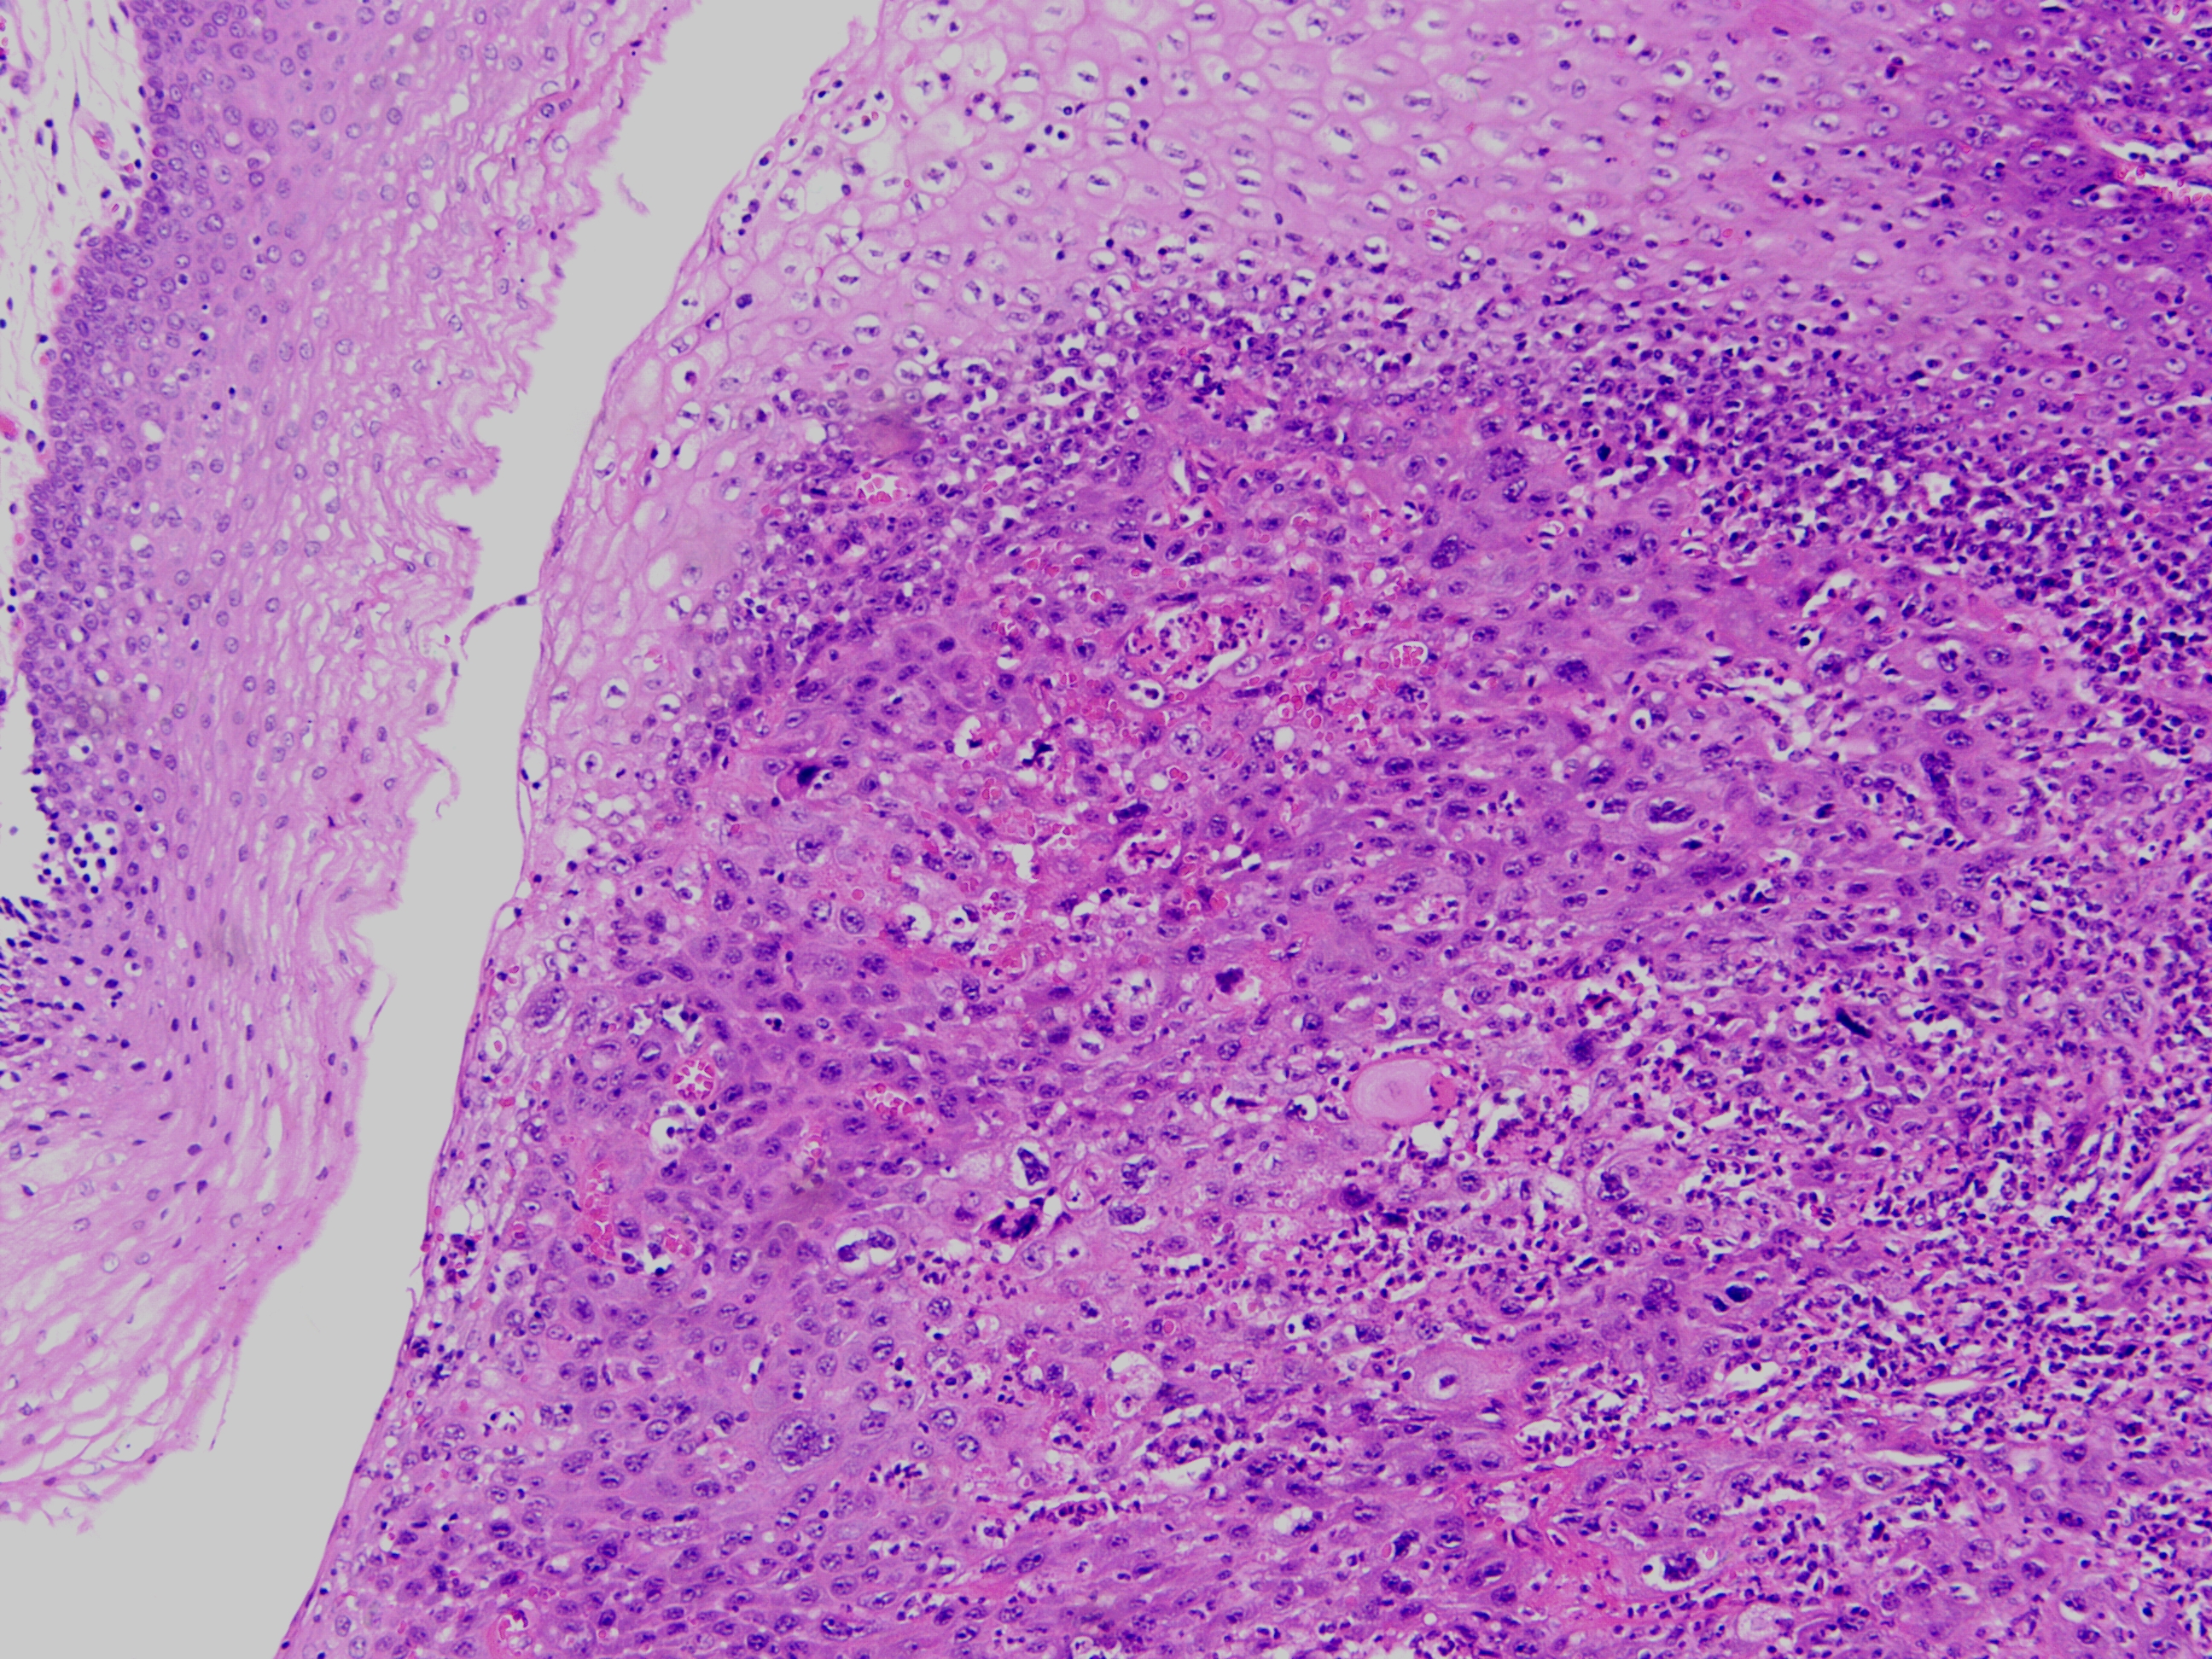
Image 1: H&E stain, 10x objective.
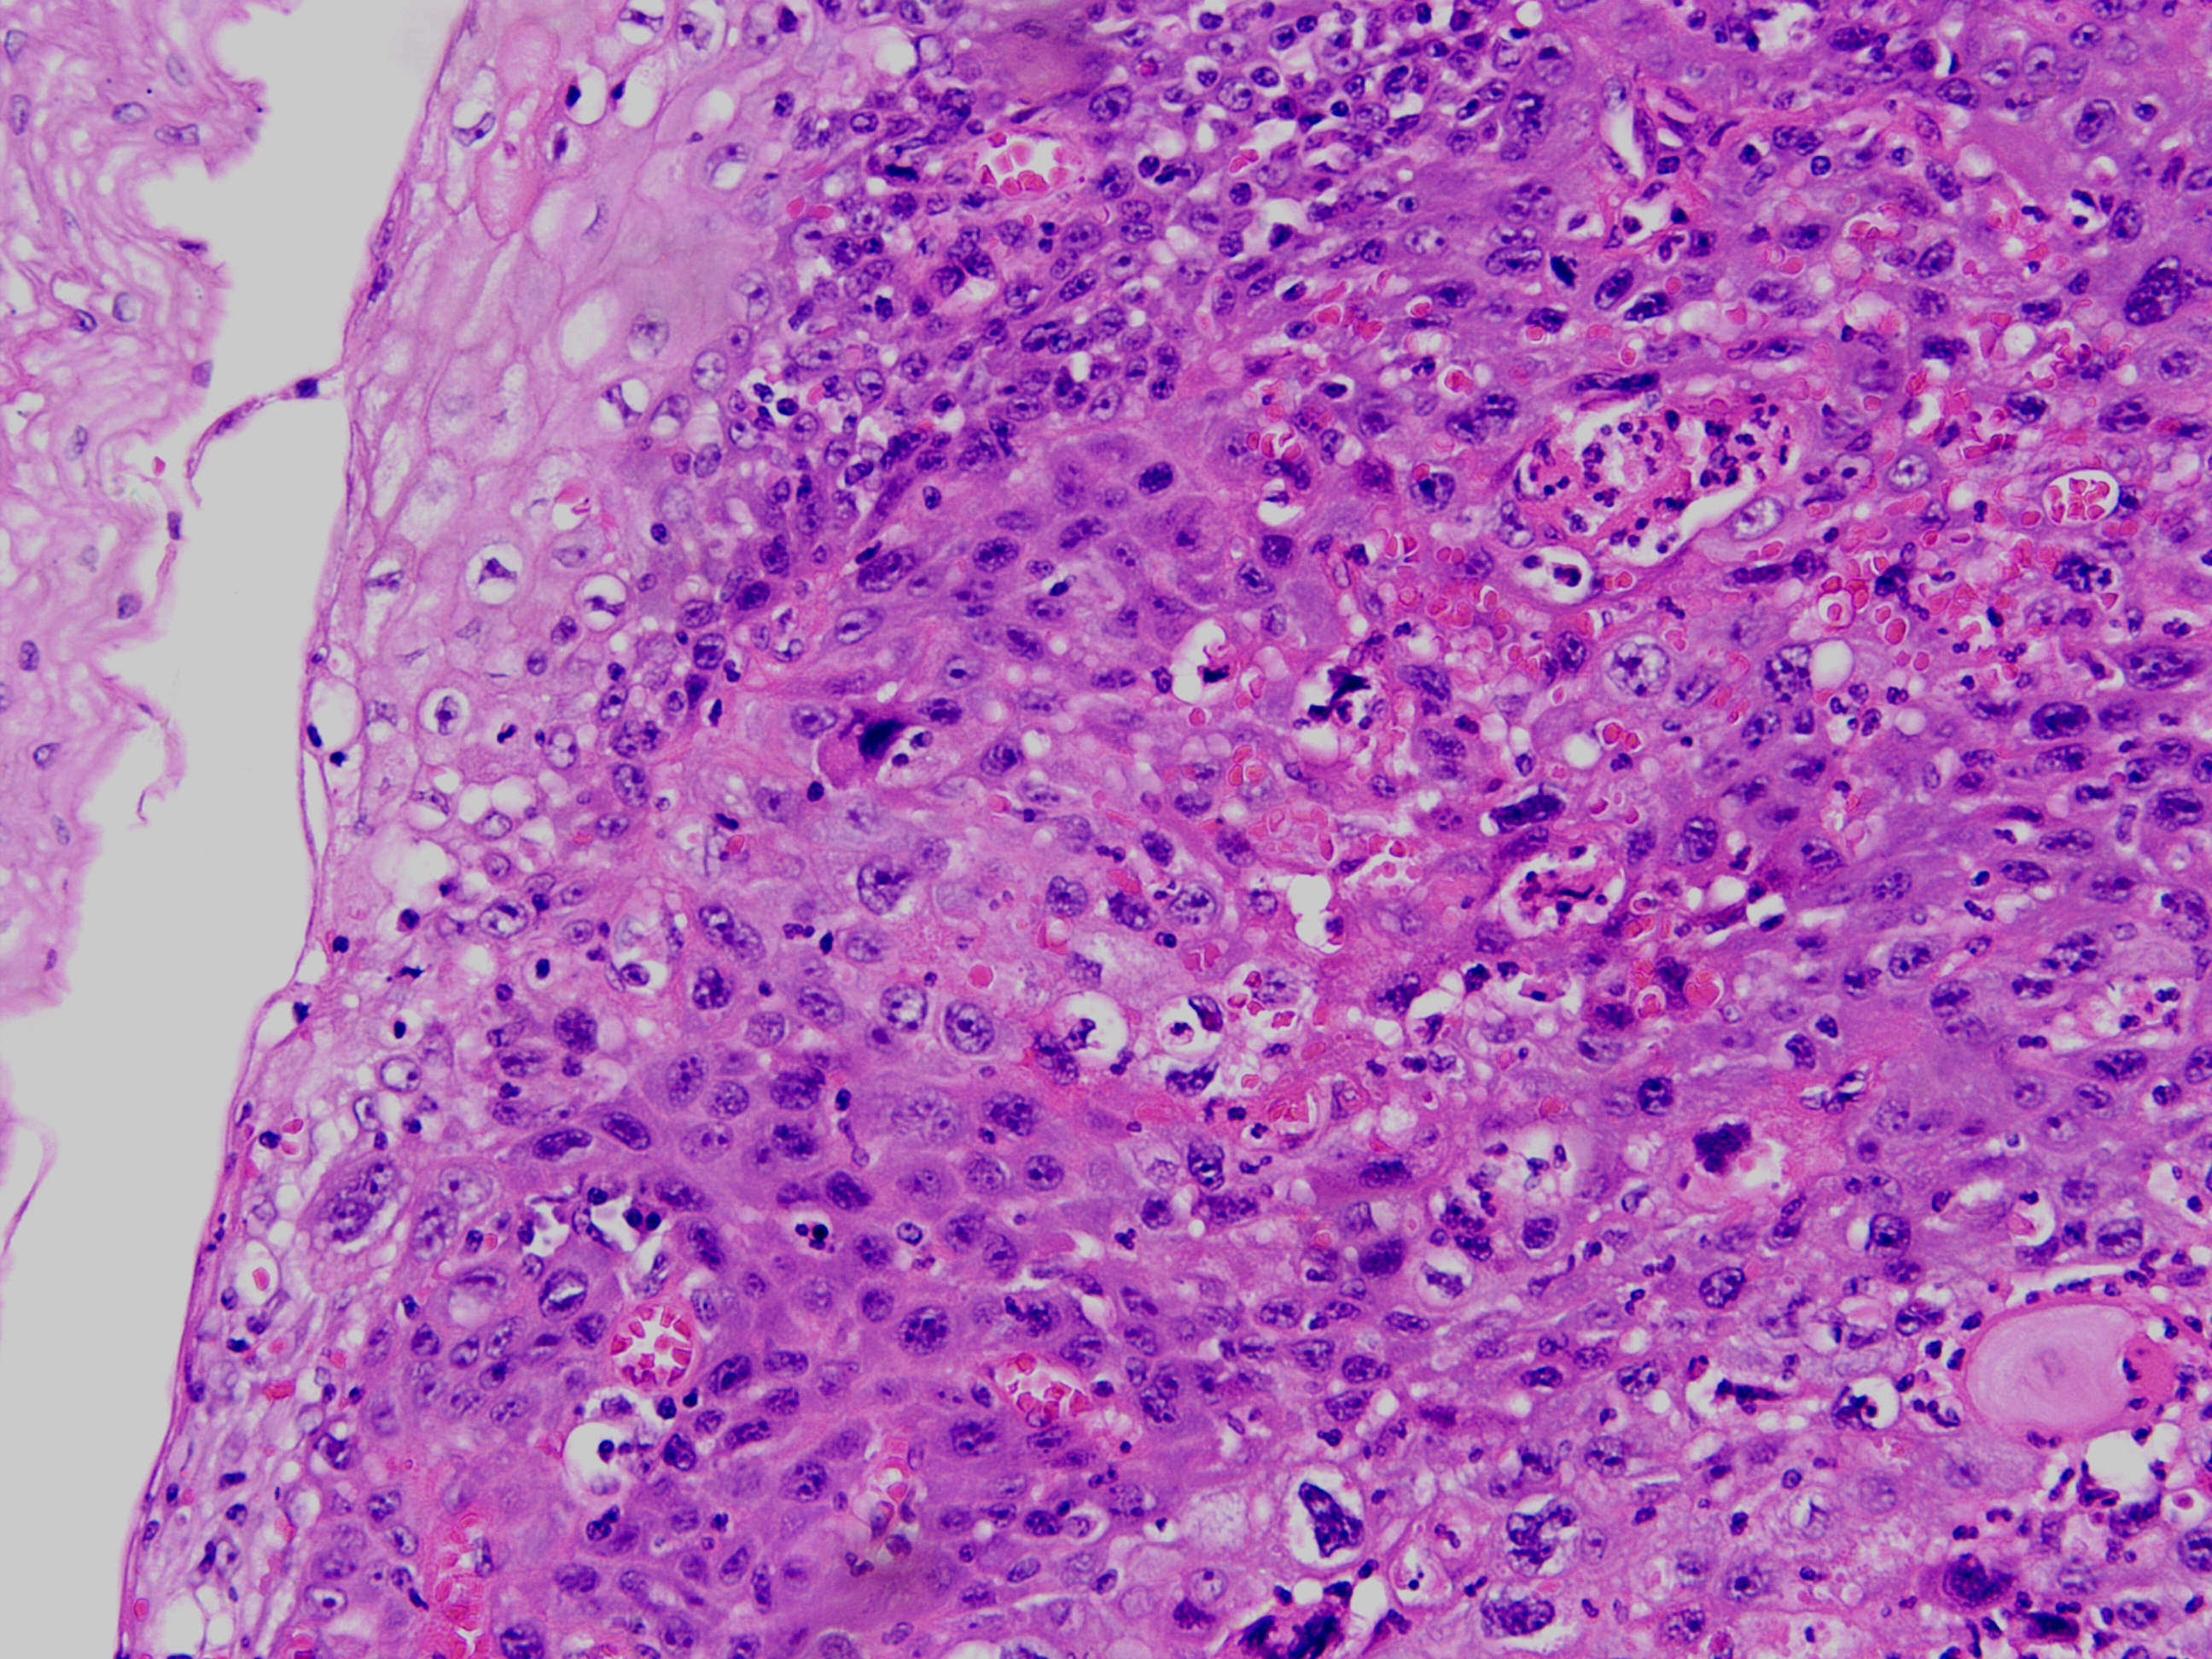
Image 2: H&E stain, 20x objective.
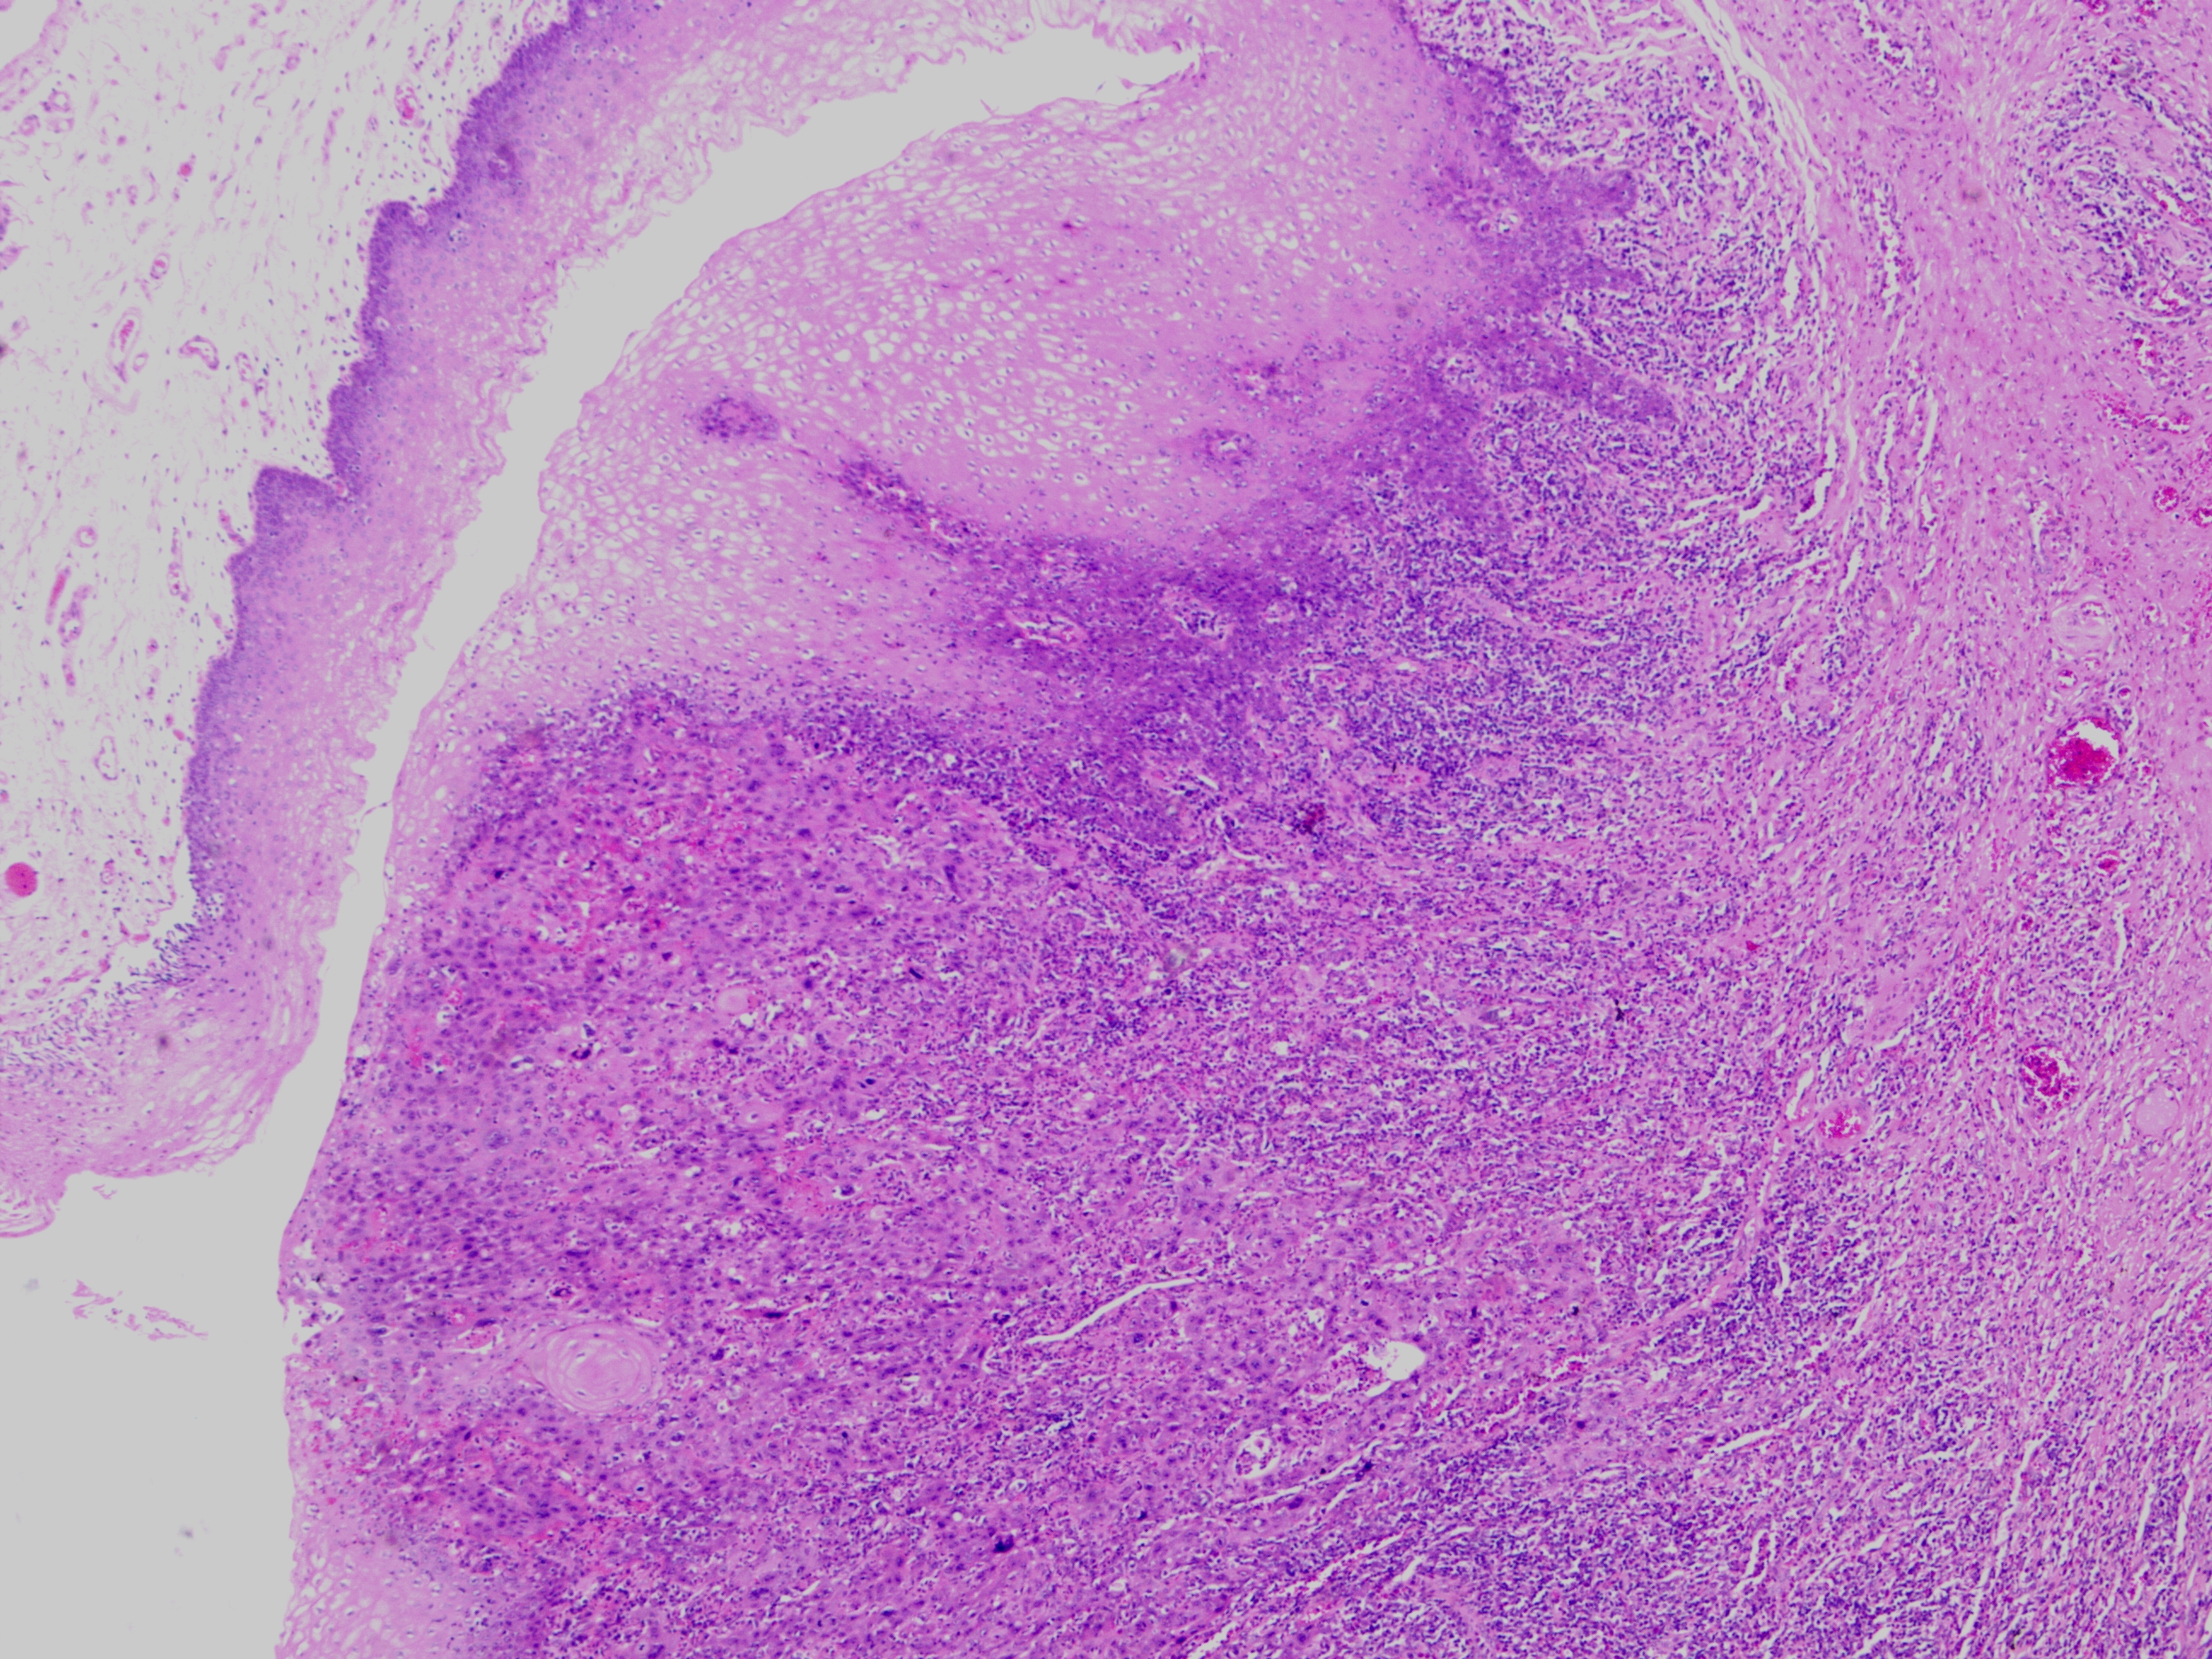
Image 3: H&E stain, 4x objective.
Hematoxylin and eosin section from the buccal mucosa, with the tumor photographed through the microscope.
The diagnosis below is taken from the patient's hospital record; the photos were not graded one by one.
The tumor was diagnosed as moderately differentiated squamous cell carcinoma of the inner cheek.